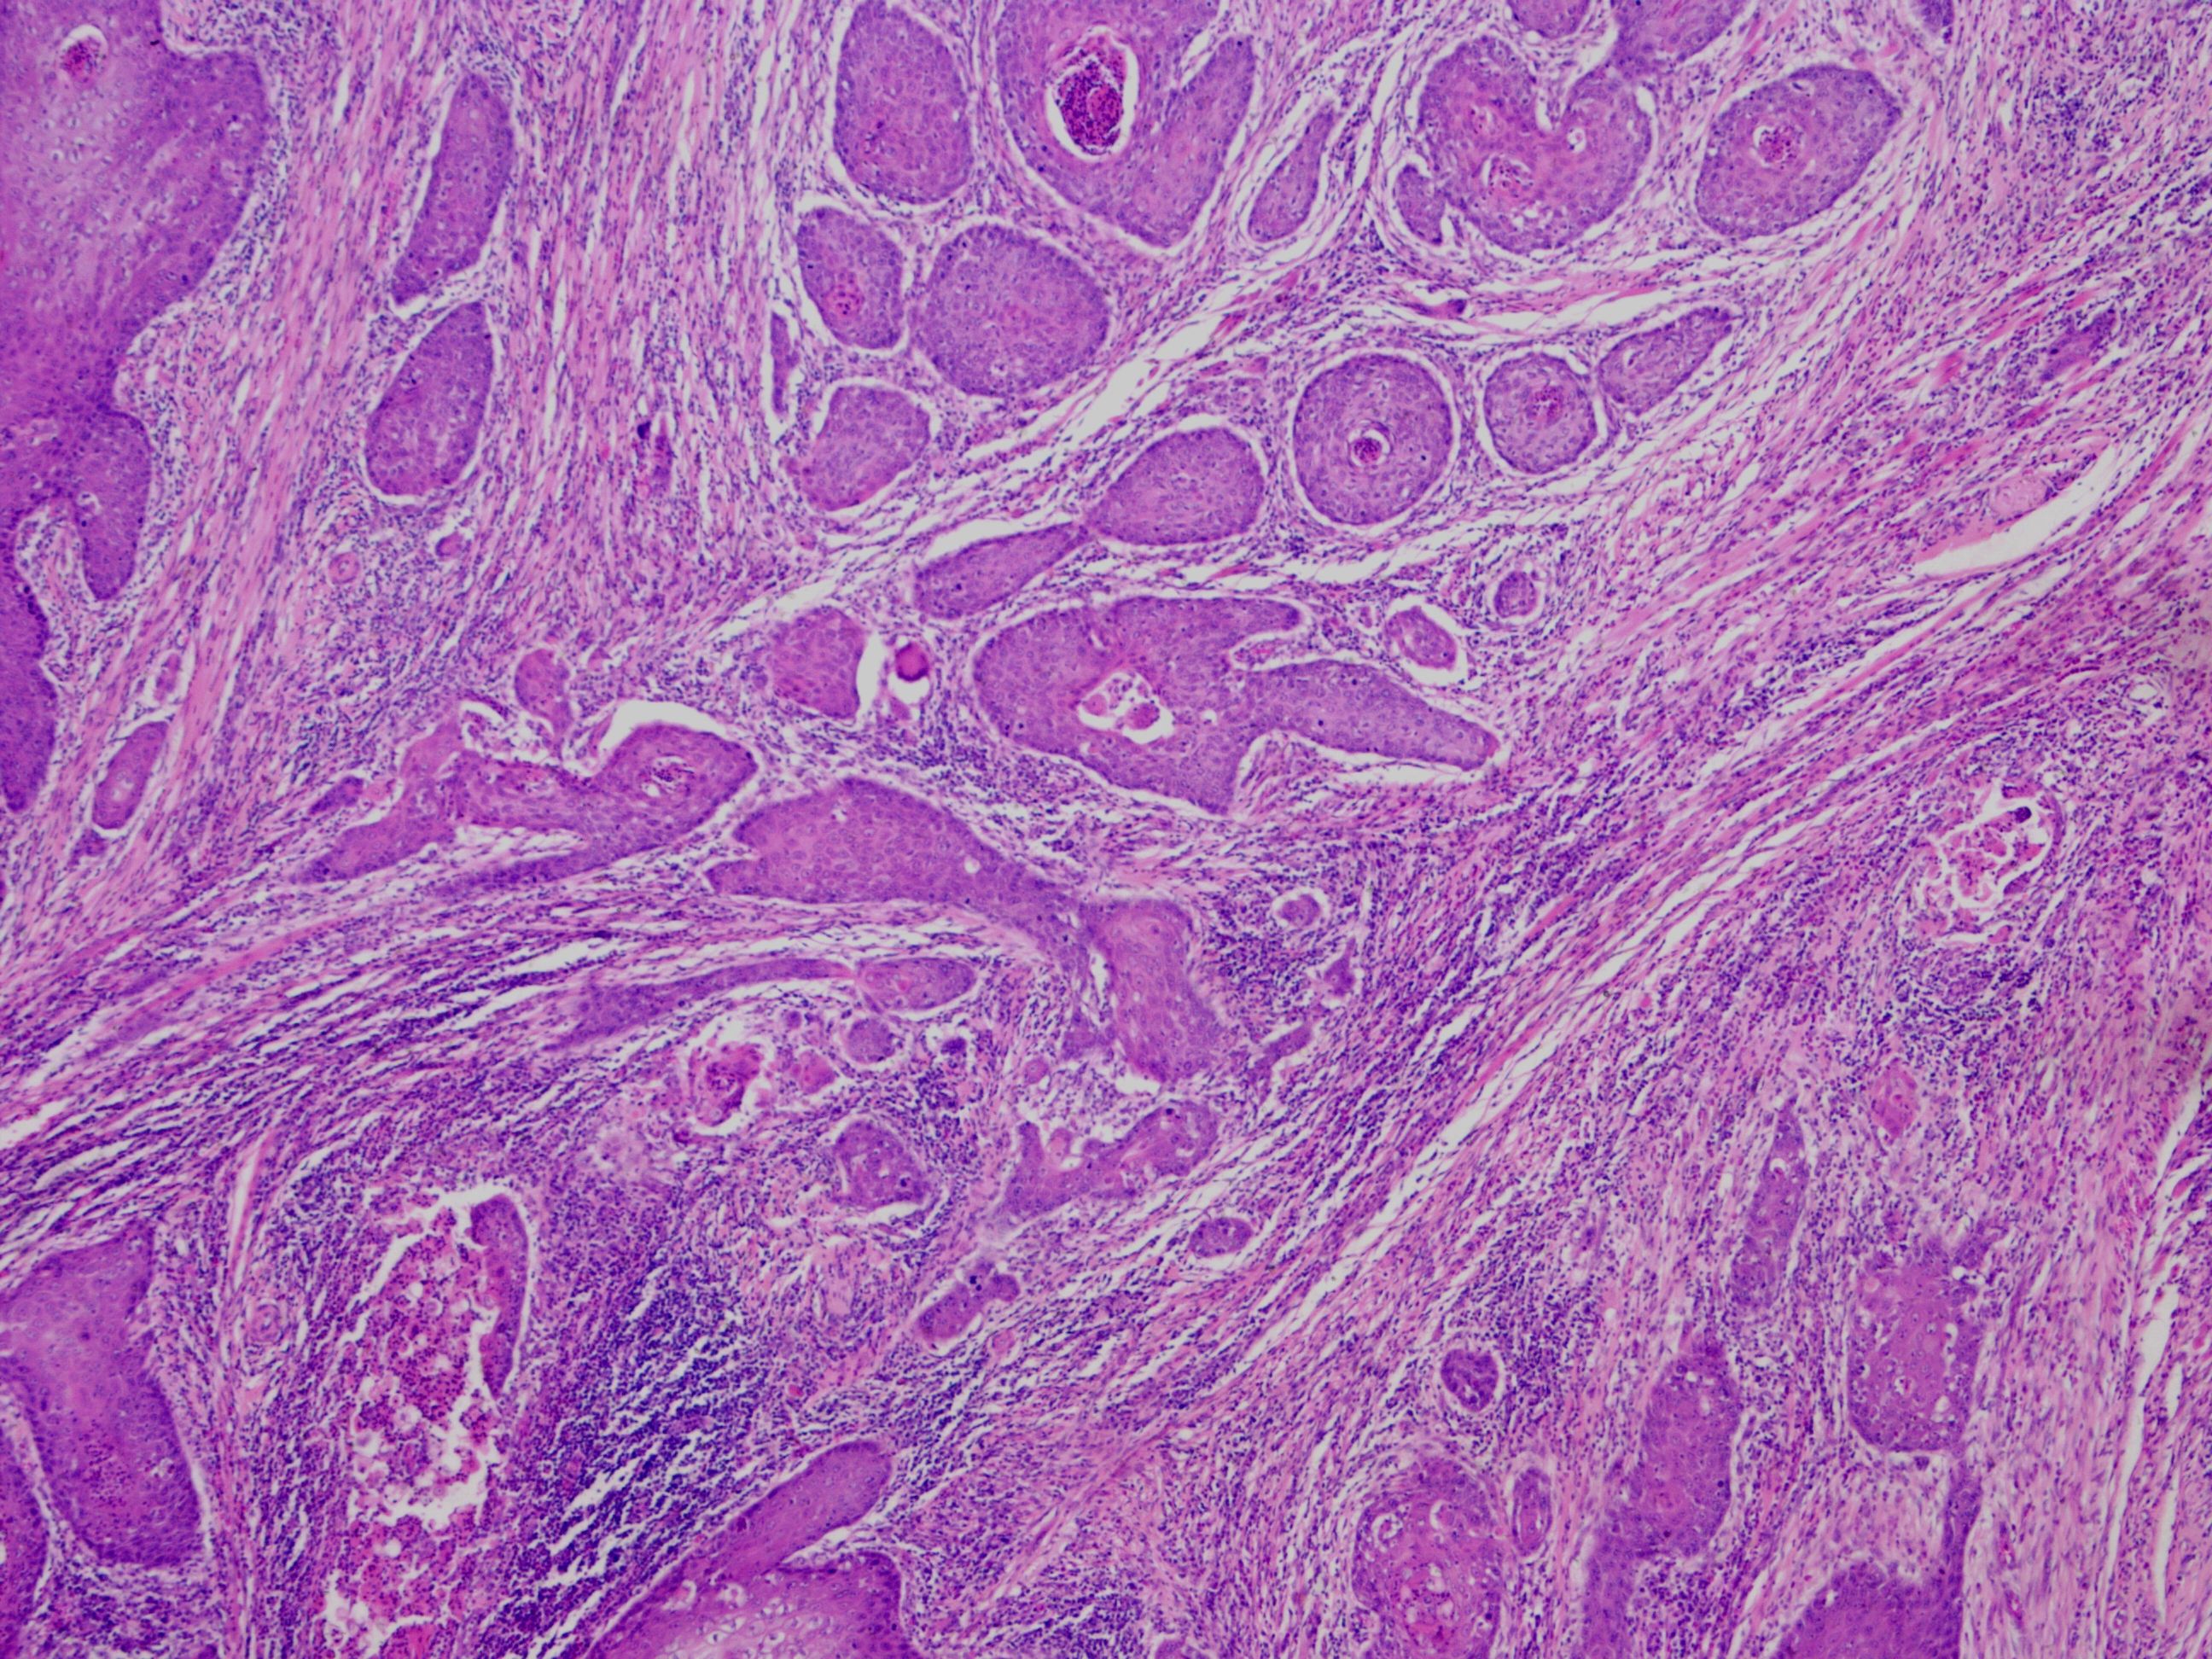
Figure 1. H&E, ×40.
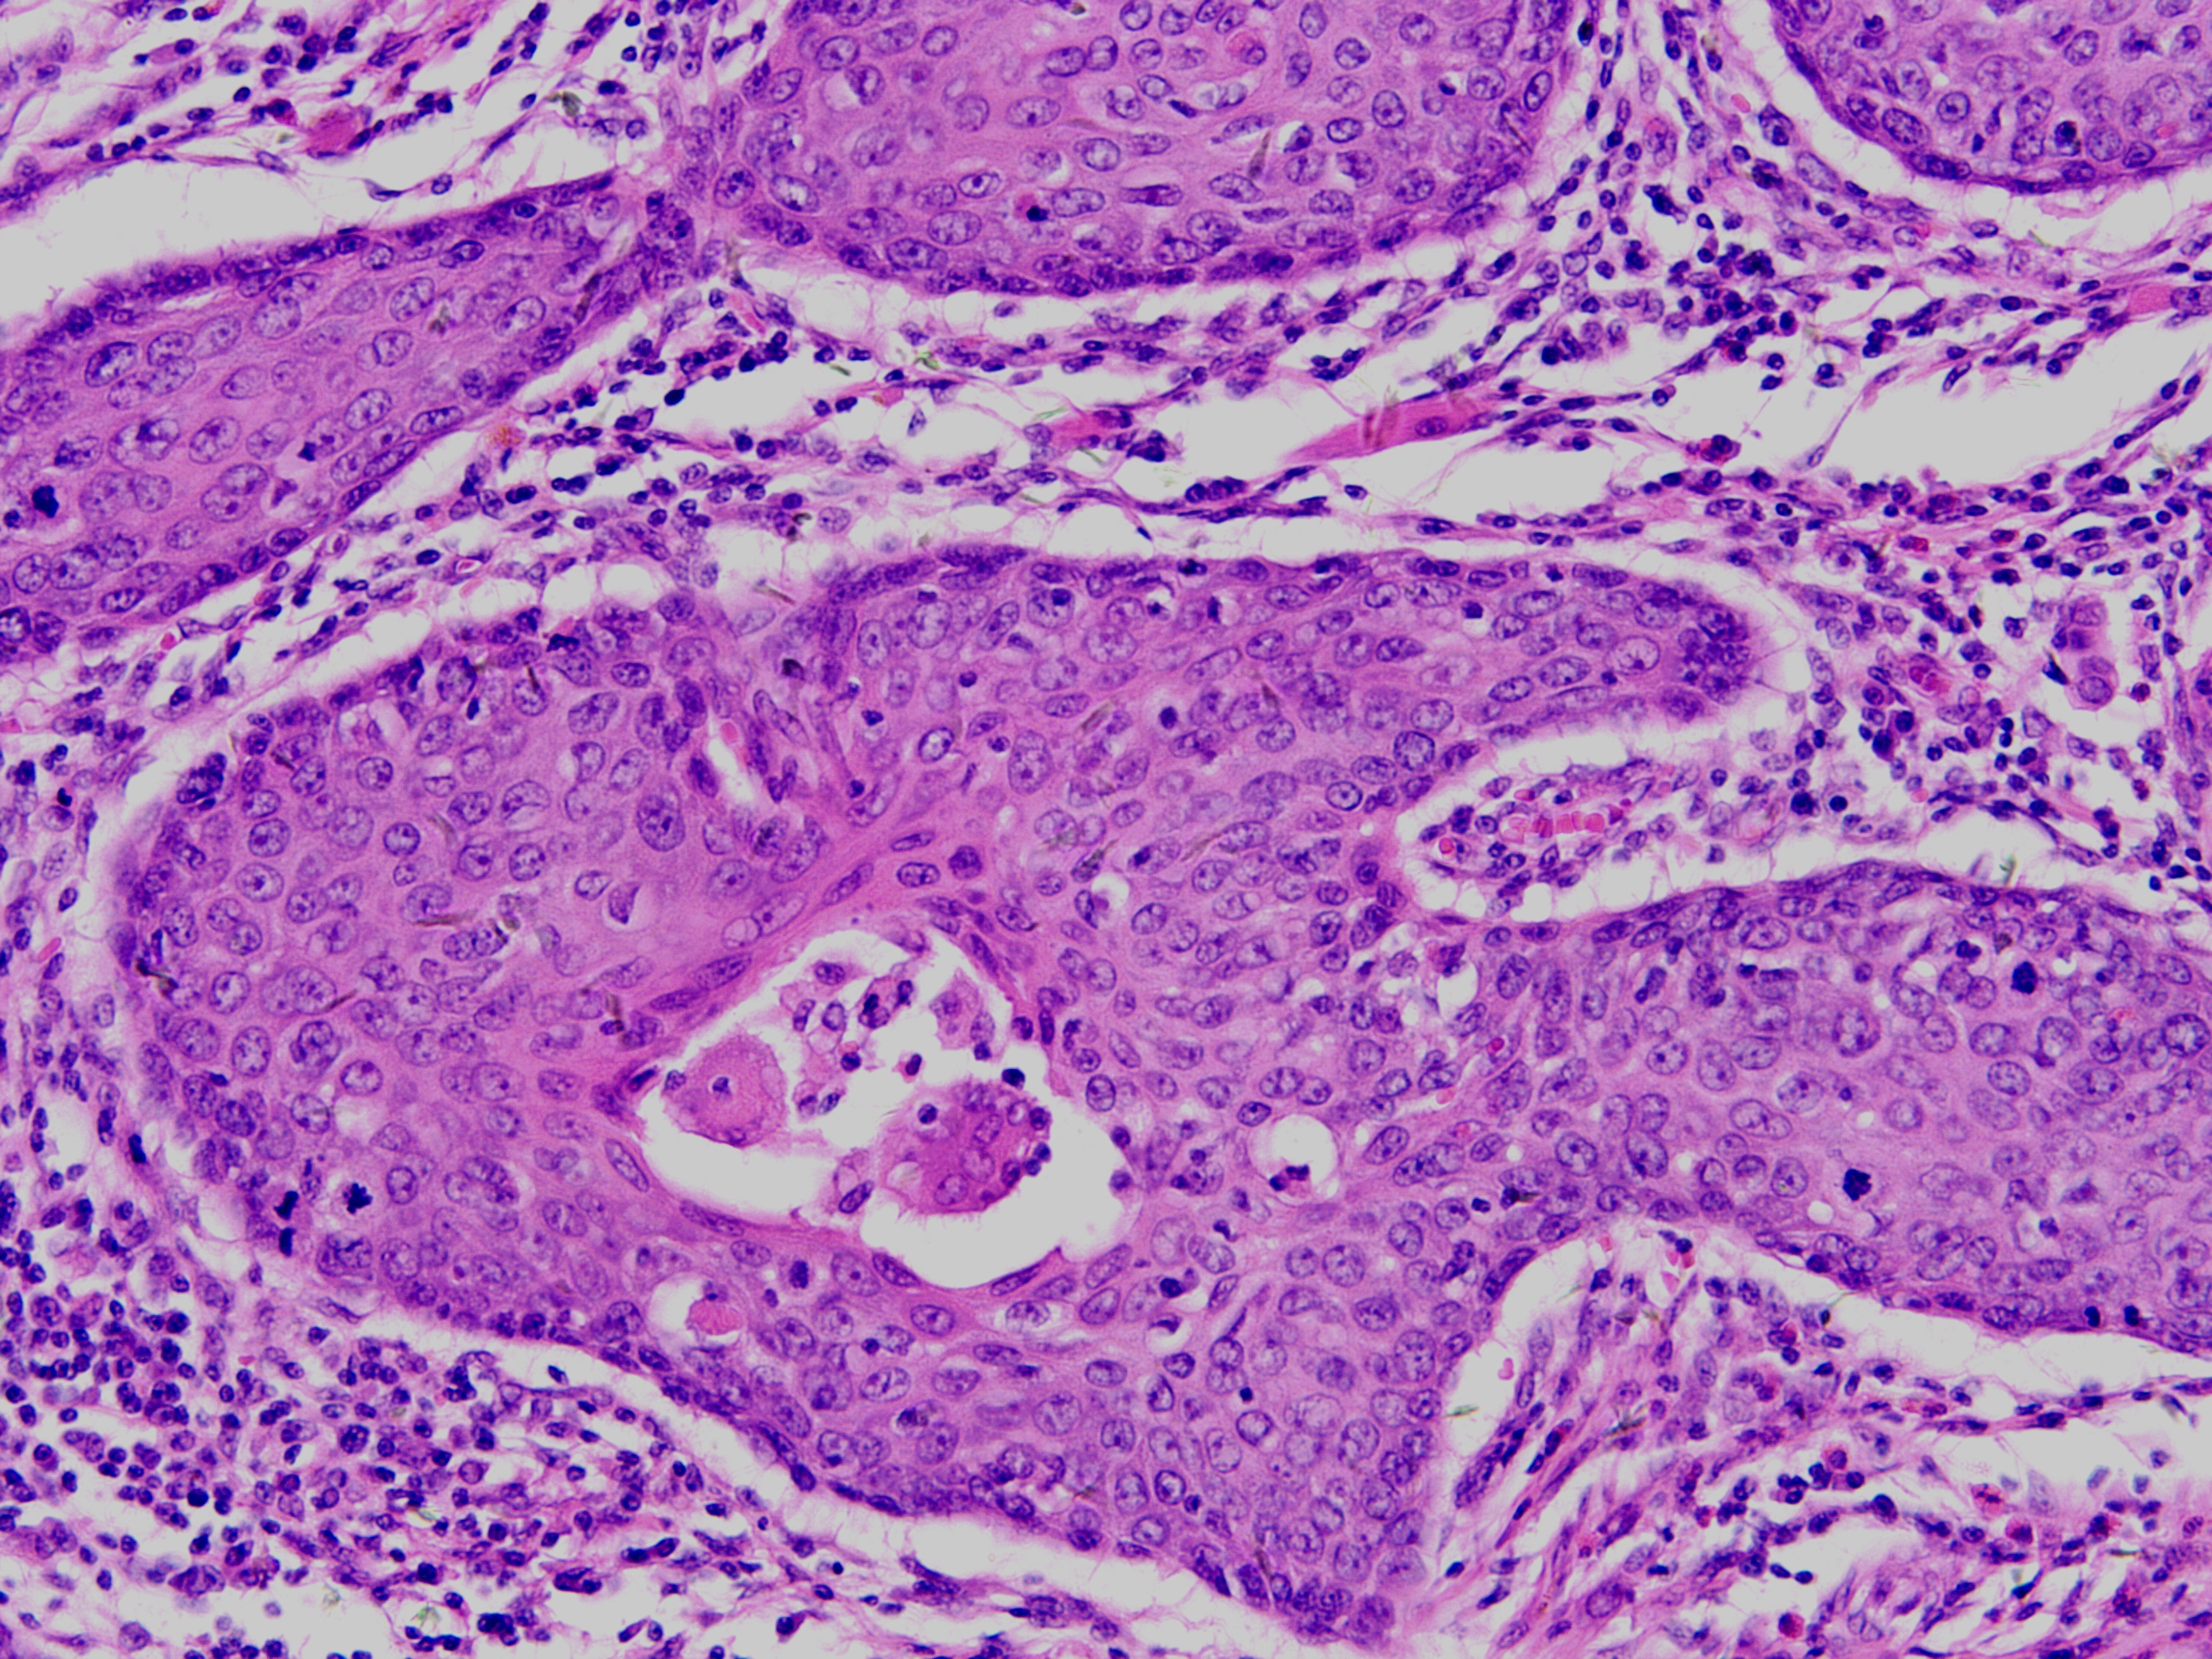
Figure 2. H&E, ×200.
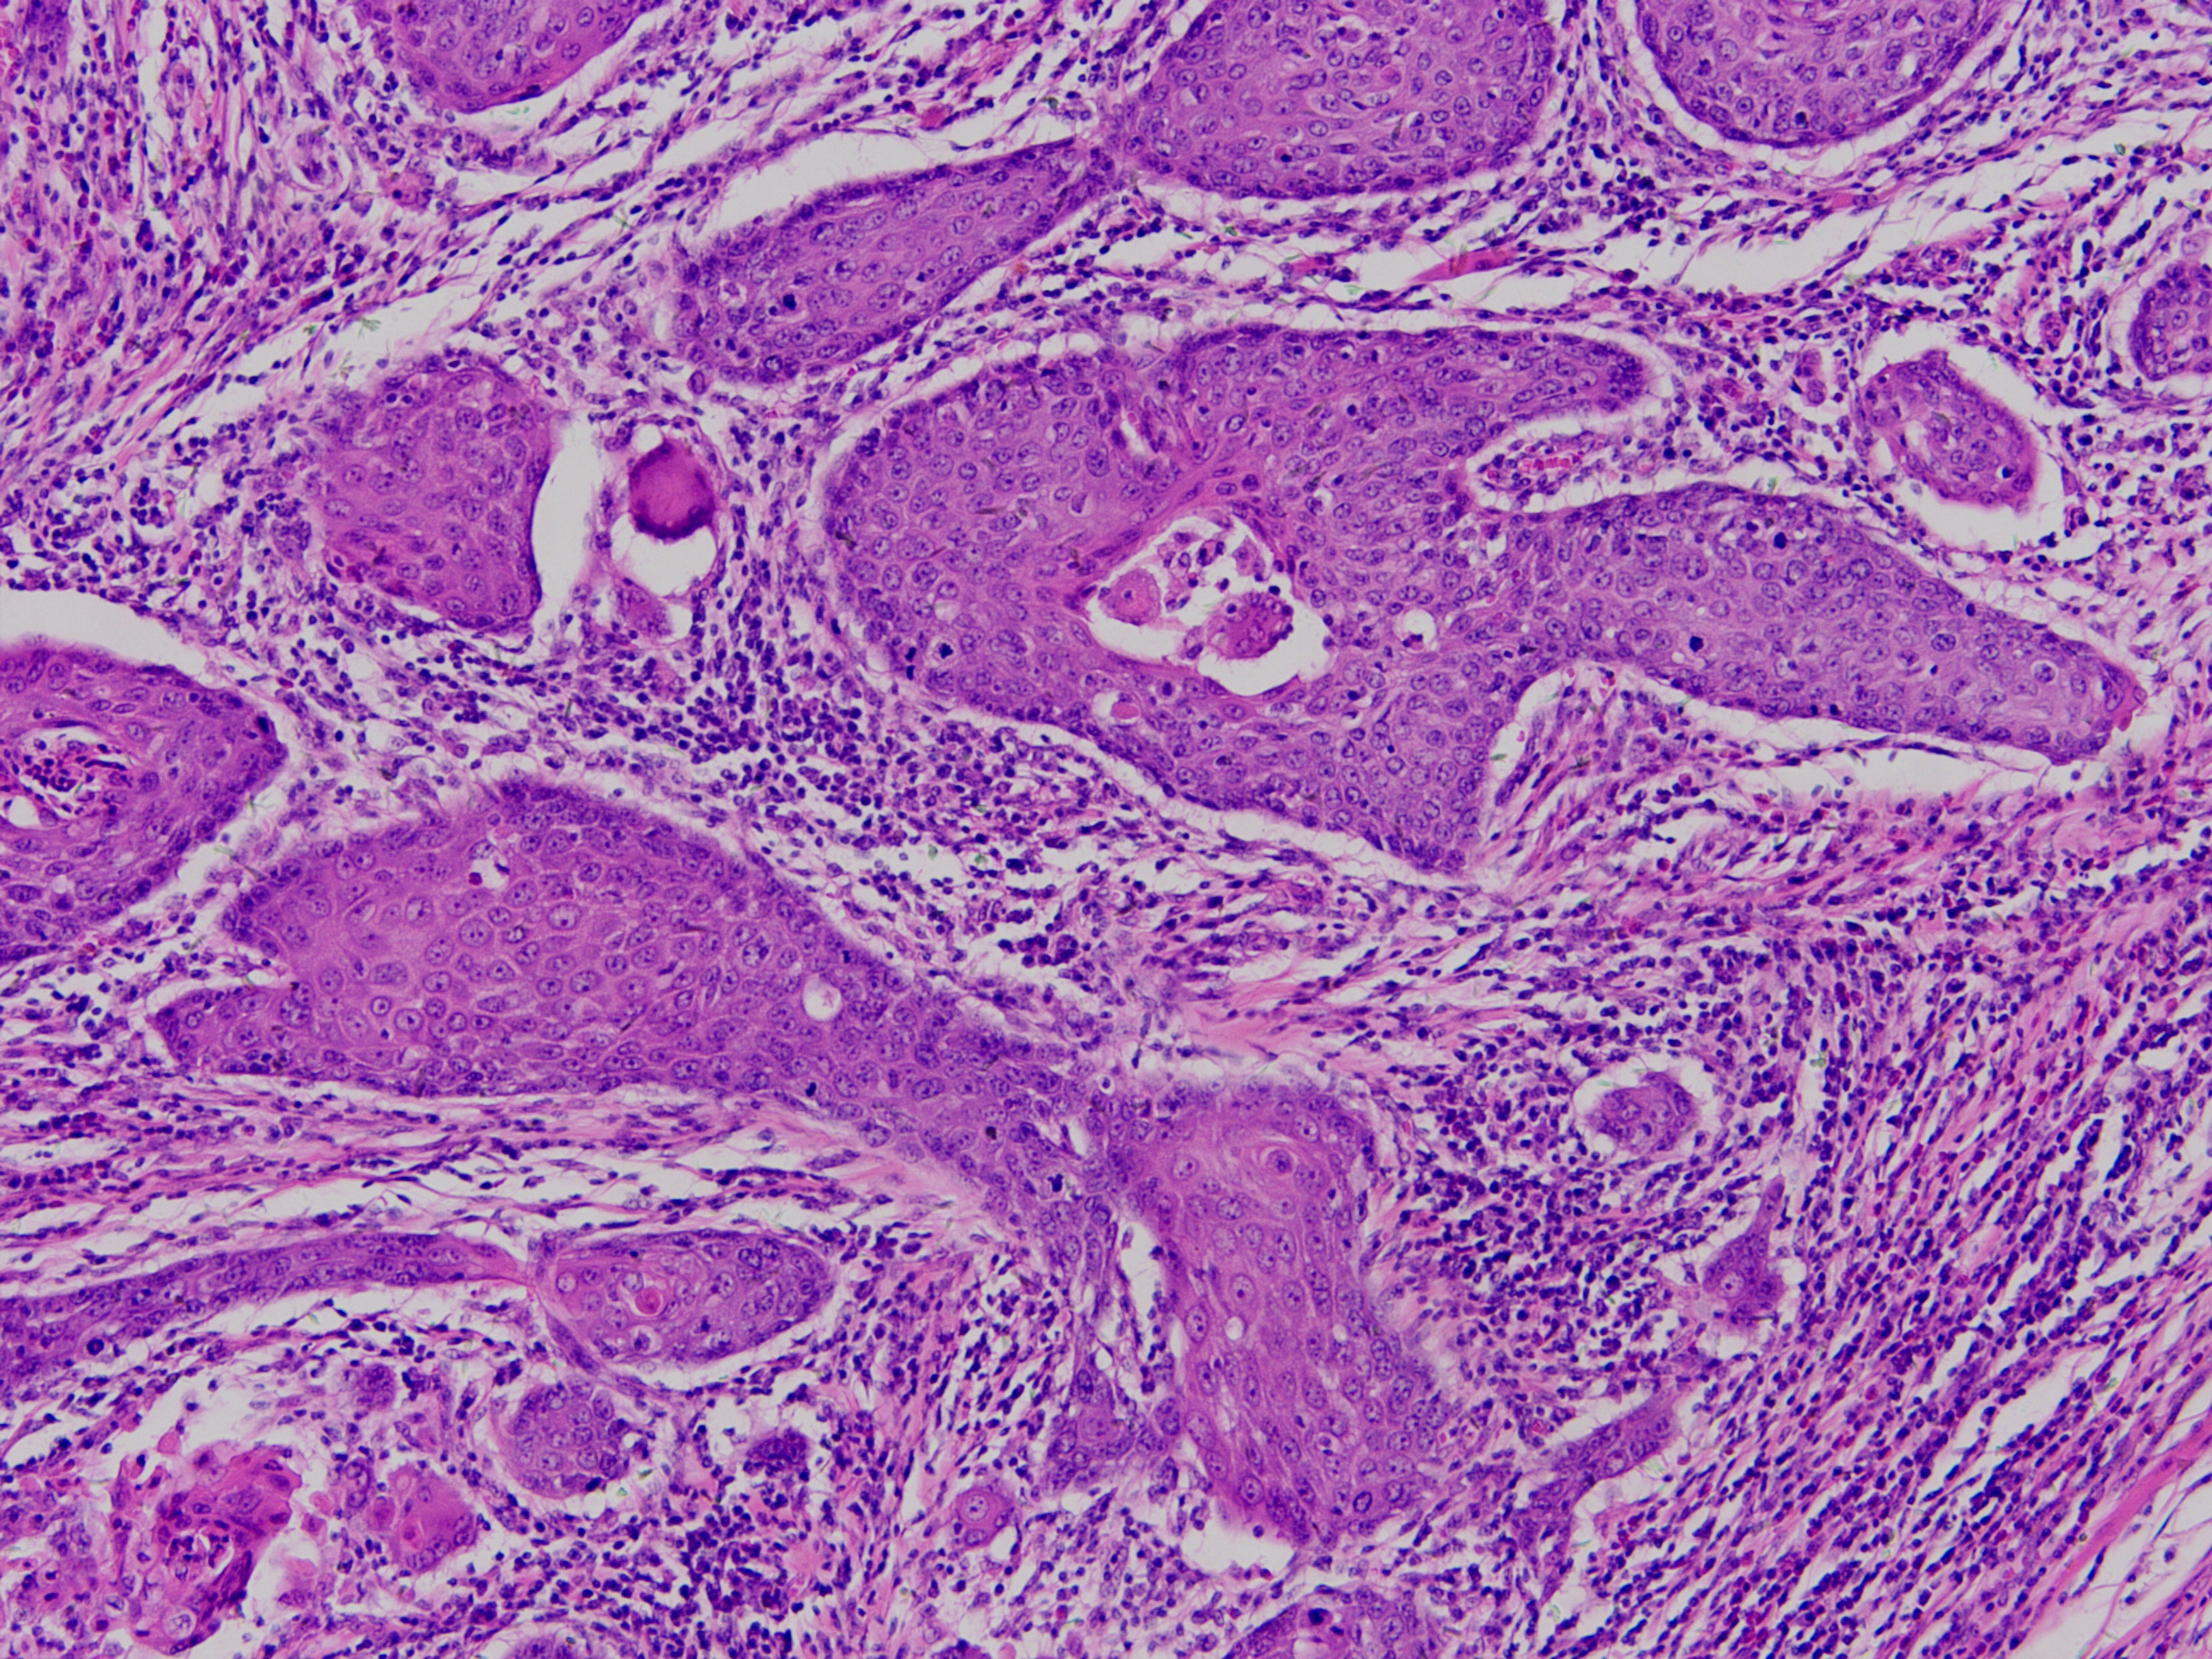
Figure 3. H&E, ×100.
Three views of one area: a lesion removed from the tongue, stained with H&E, showing the core of the tumor.
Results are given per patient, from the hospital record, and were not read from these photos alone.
{
  "diagnosis": "oral squamous cell carcinoma",
  "differentiation": "moderately differentiated",
  "recorded_in_chart": {
    "perineural_invasion": false,
    "vascular_invasion": false,
    "lymph_node_metastasis": true,
    "resection_margin": "negative"
  }
}